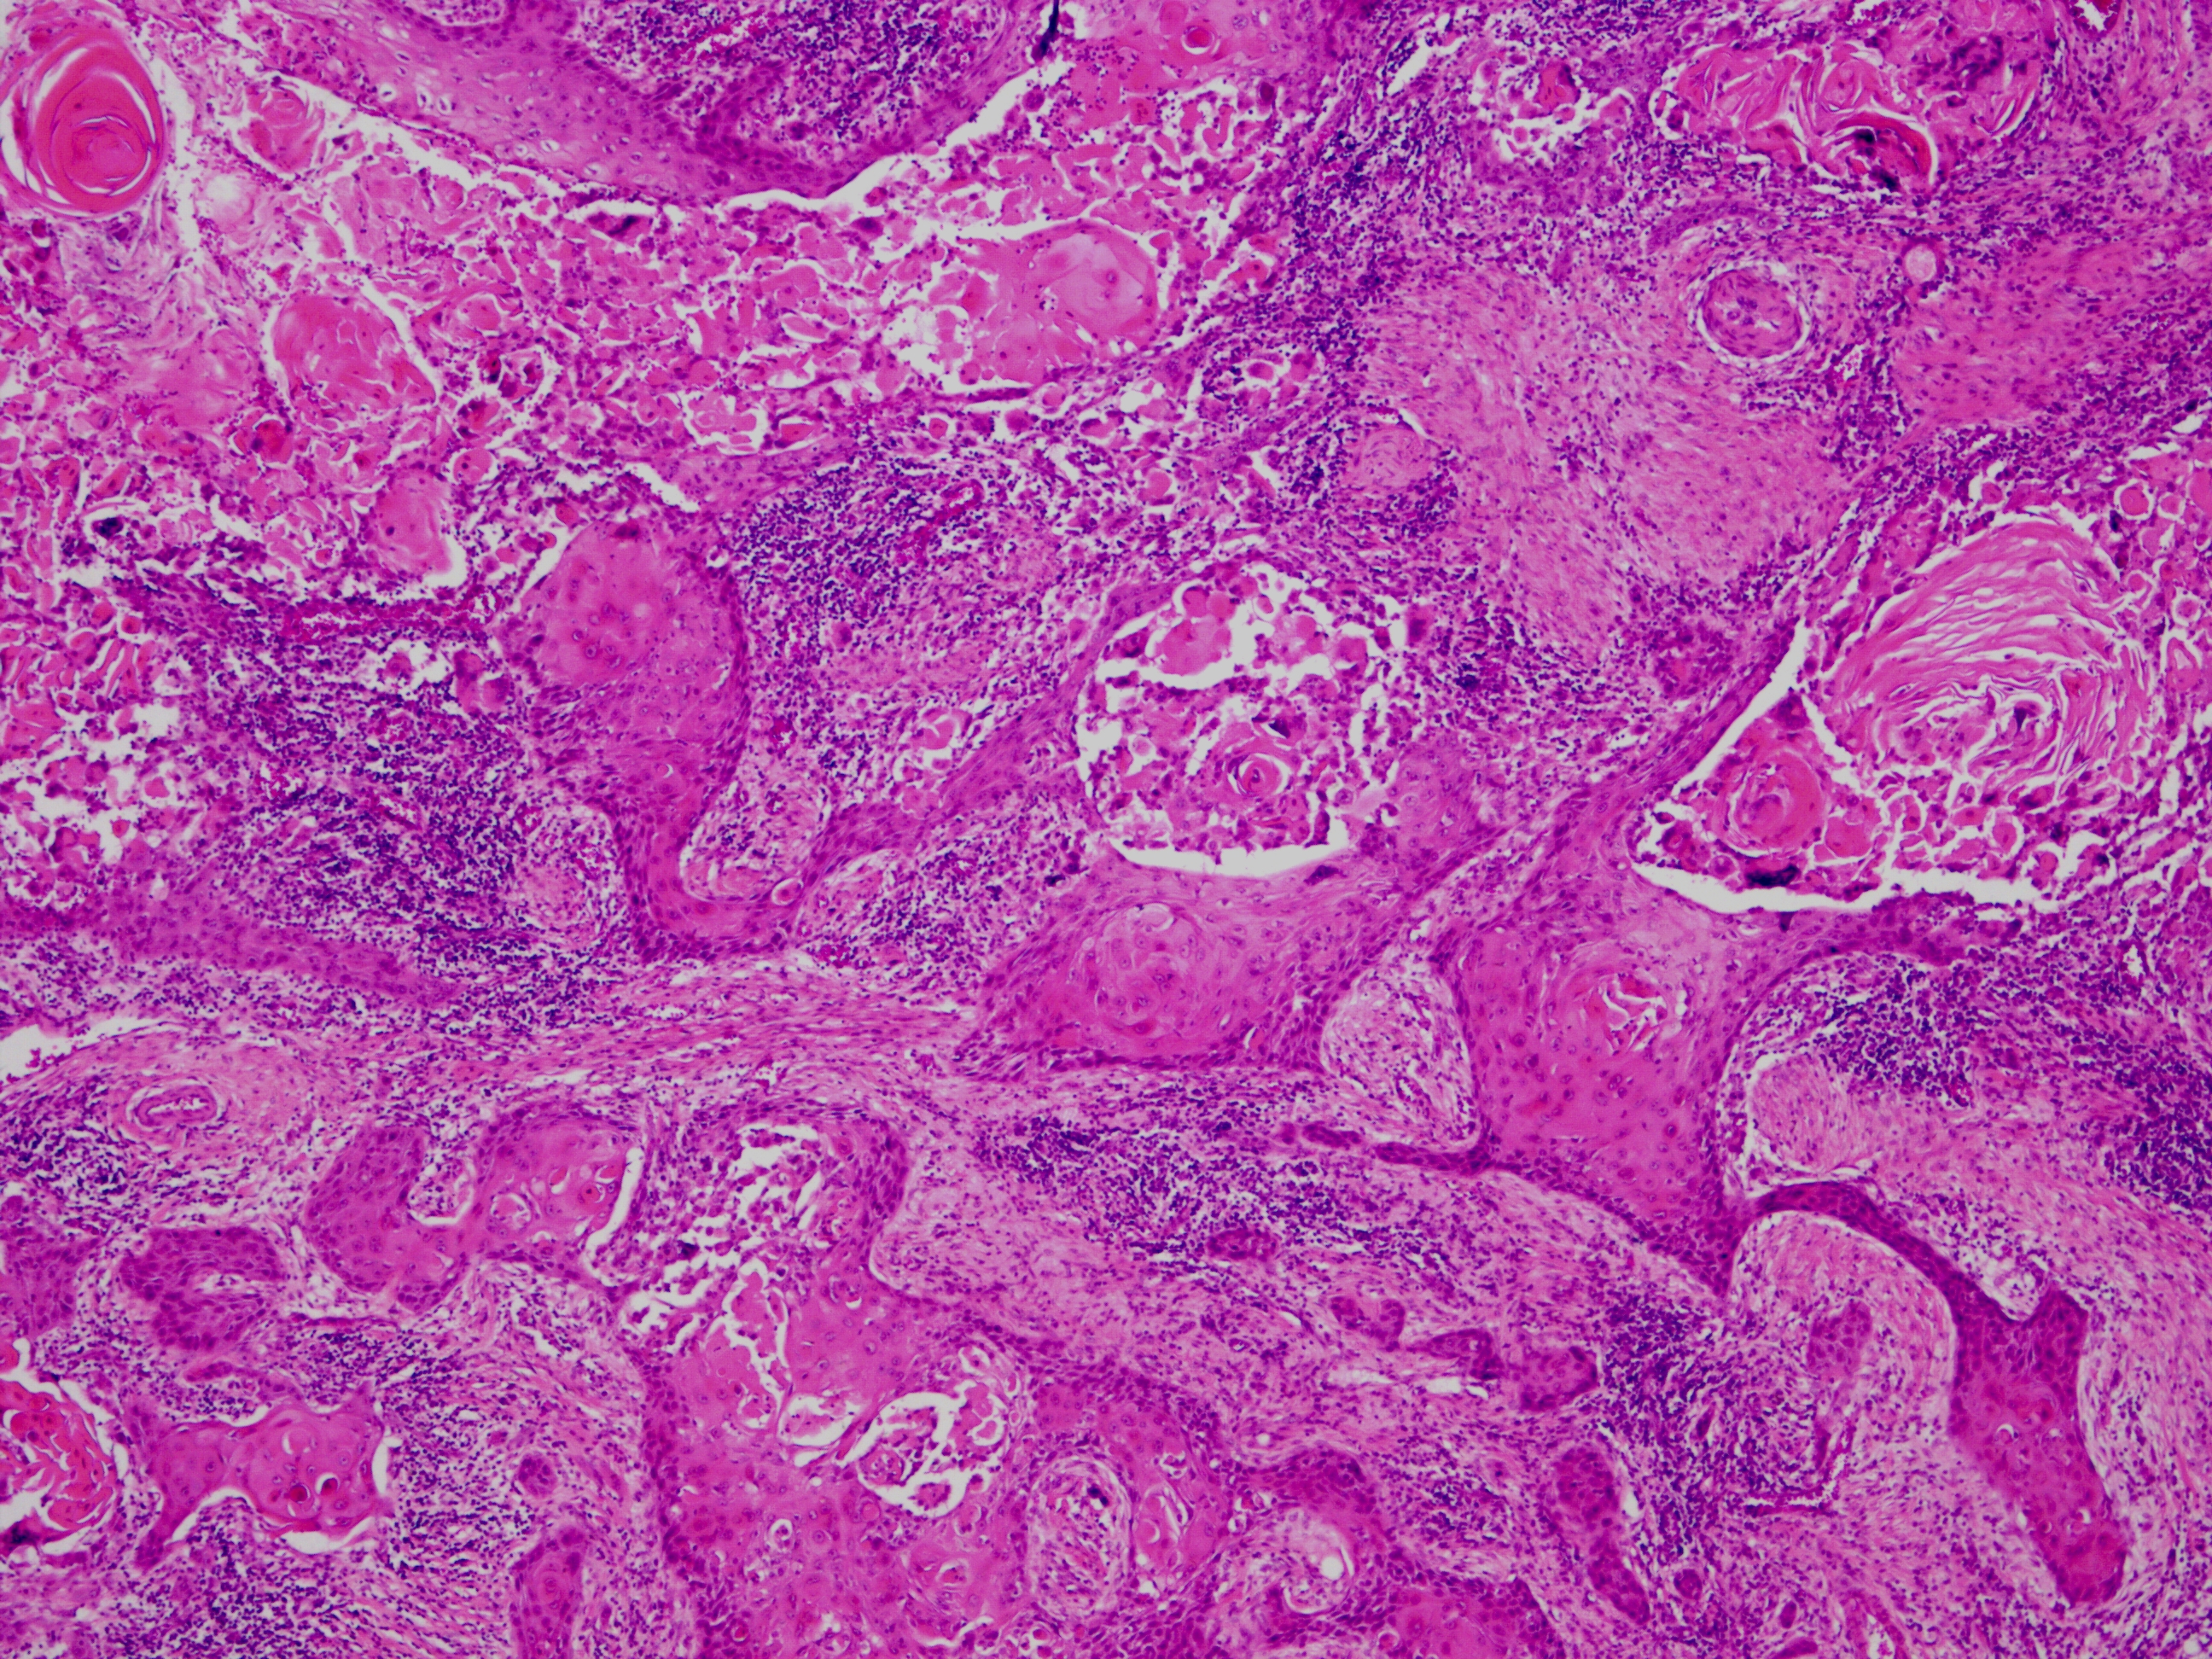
Figure 1. H&E, original magnification ×40.
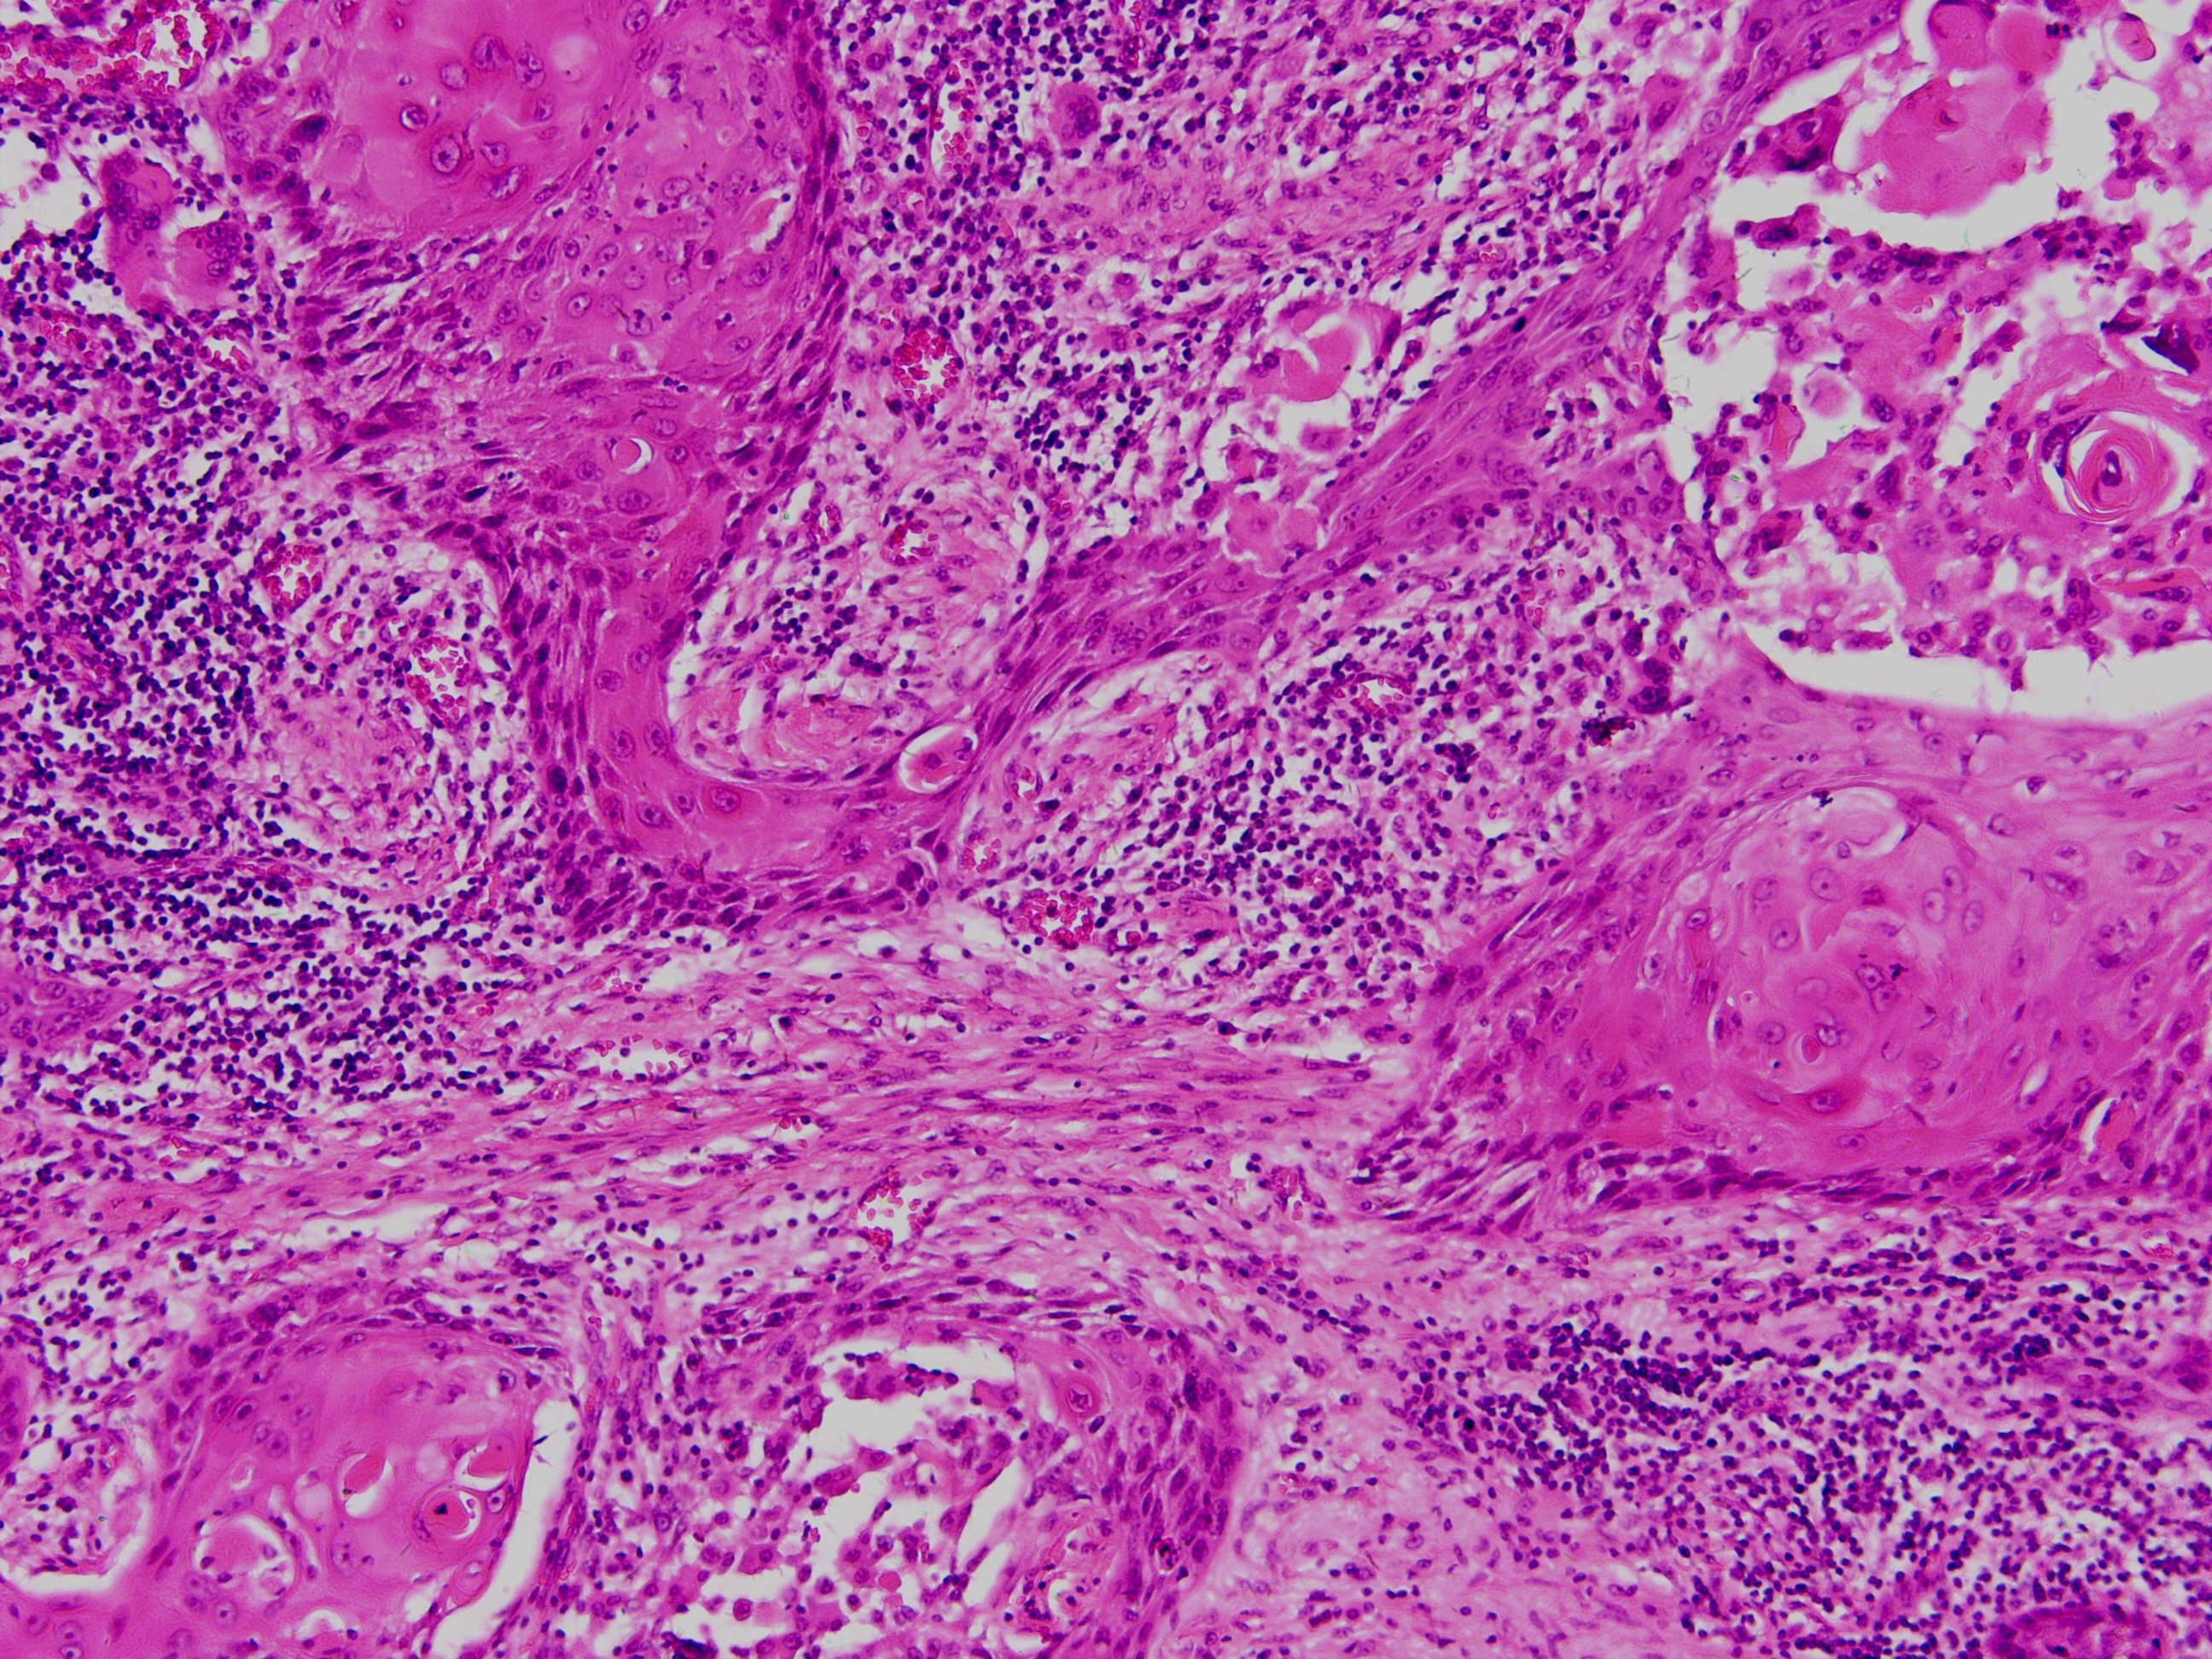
Figure 2. H&E, original magnification ×100.
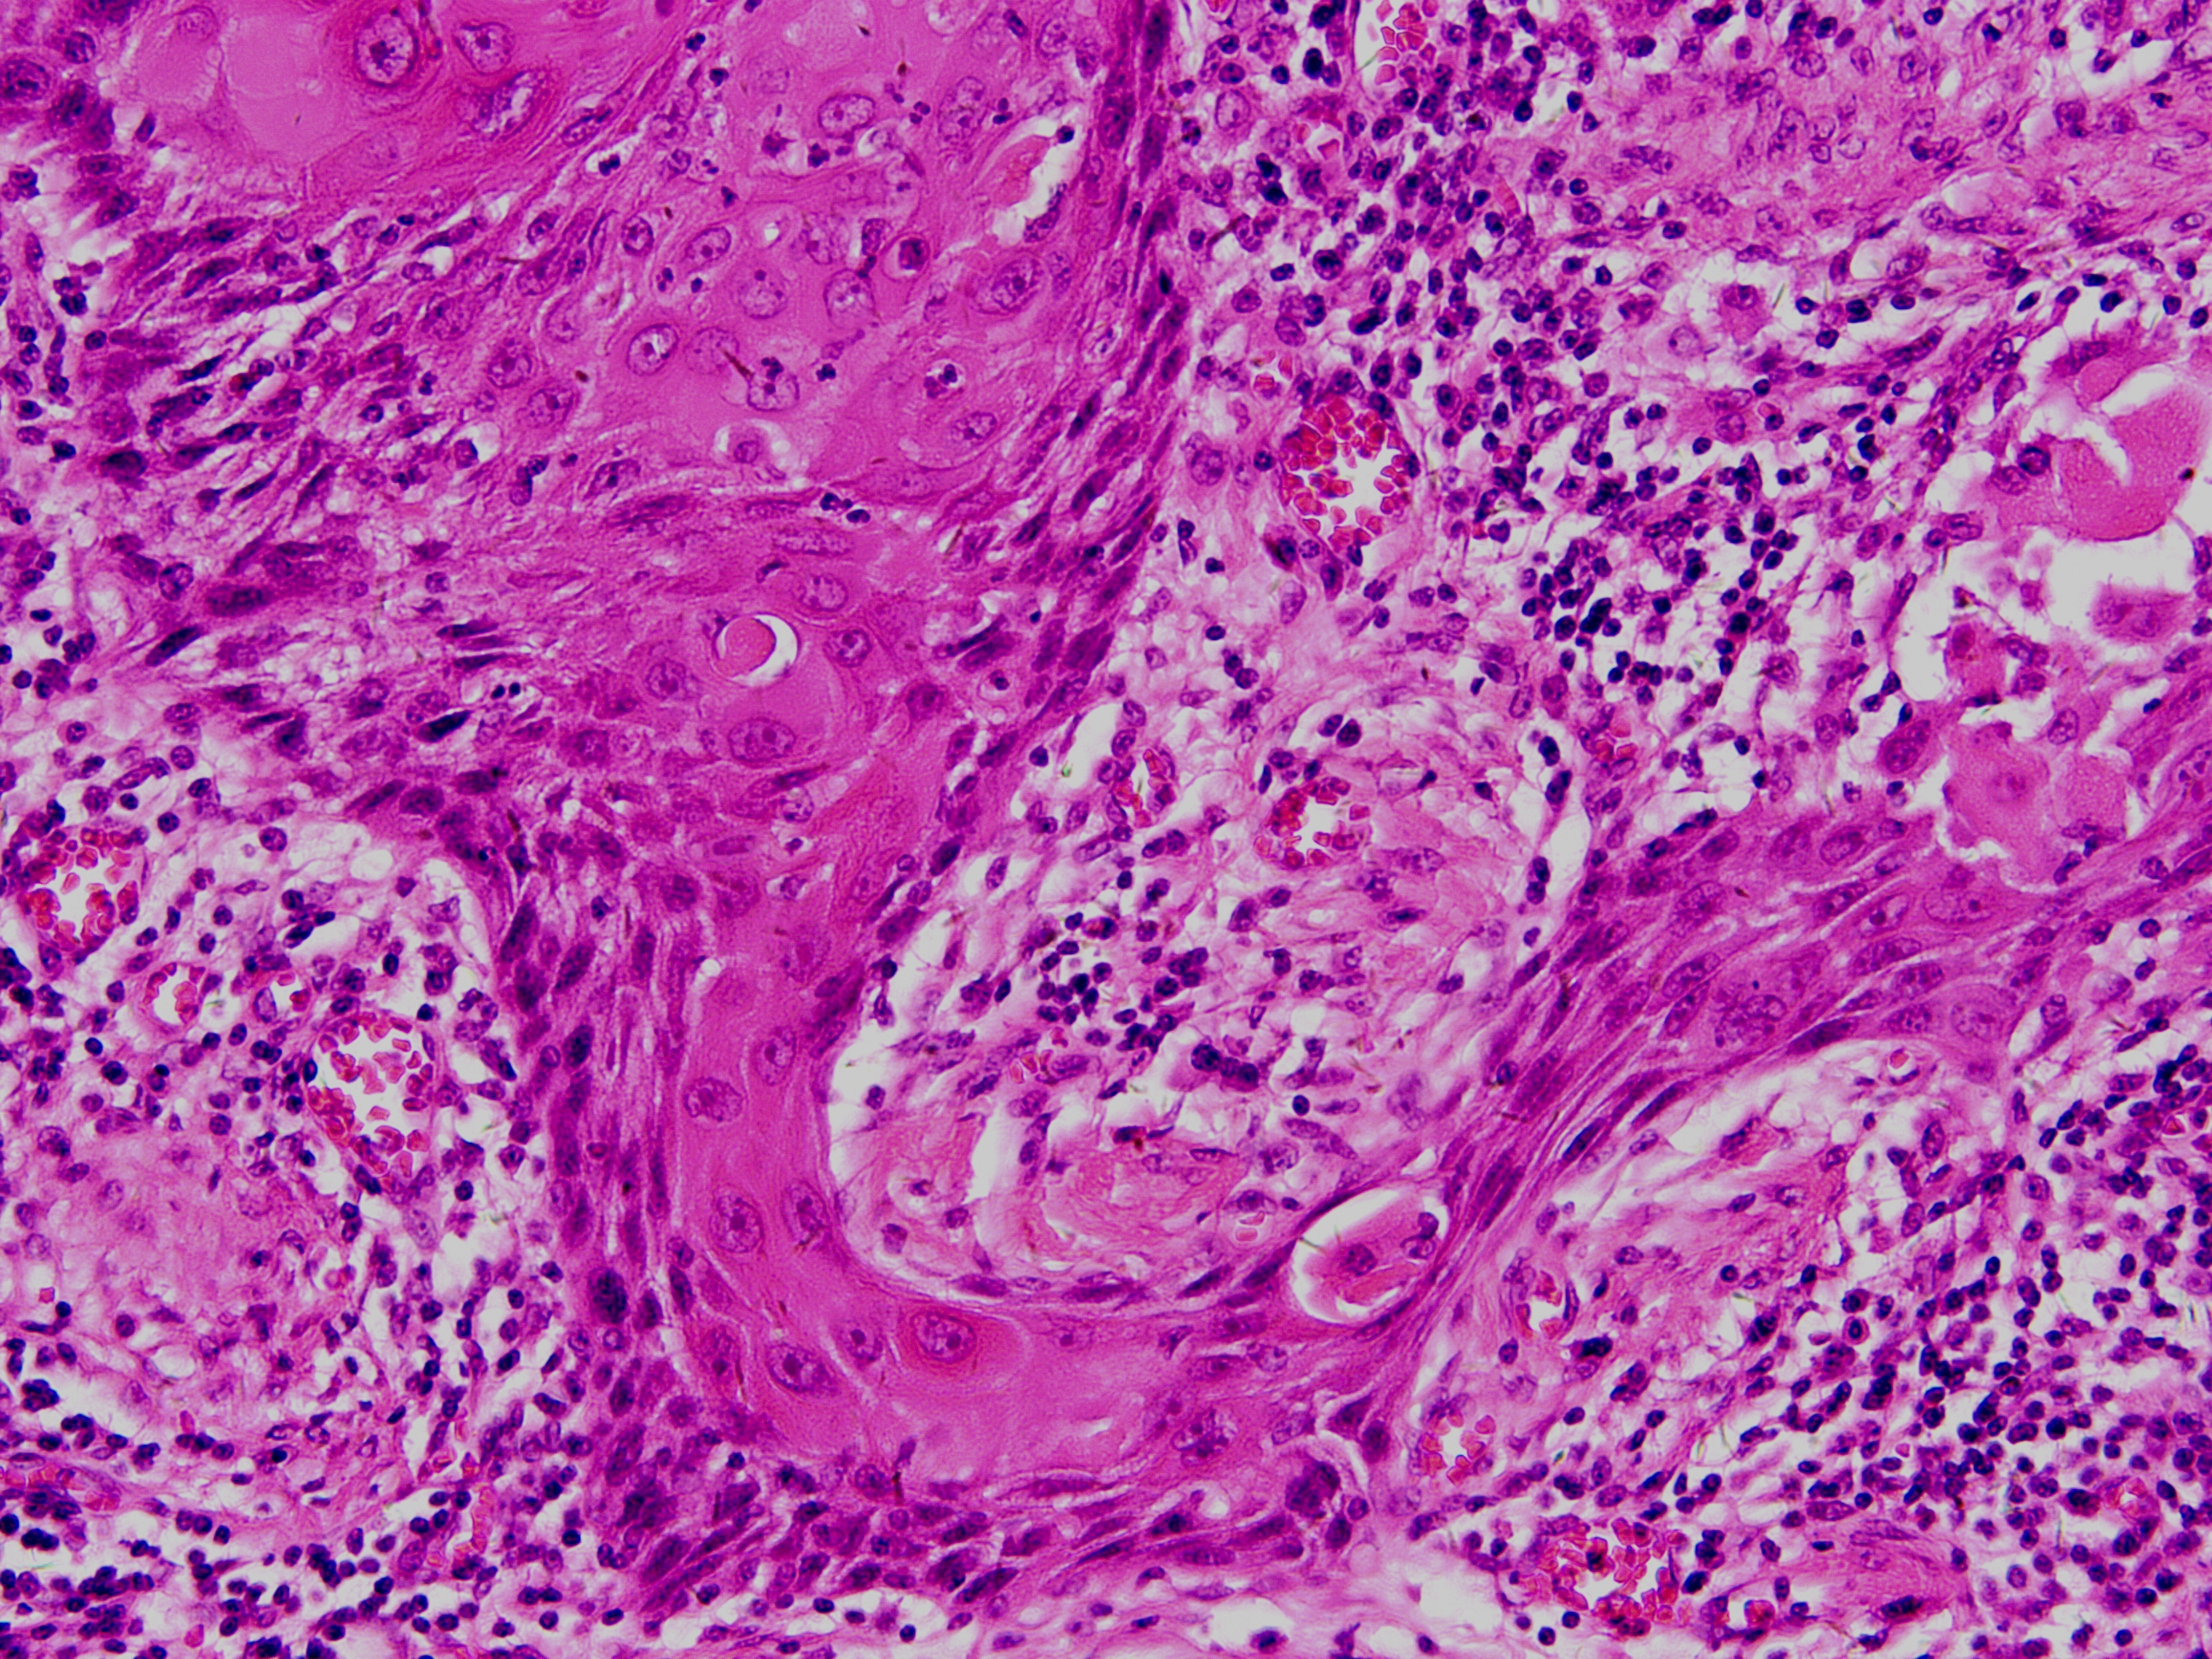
Figure 3. H&E, original magnification ×200.
Three views of one area: a lesion removed from the inner cheek, stained with H&E, showing the core of the tumor.
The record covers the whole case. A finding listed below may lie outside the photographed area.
Diagnosis: oral squamous cell carcinoma
Differentiation: well differentiated
Vascular invasion: not noted
Perineural invasion: not noted
Regional lymph node metastasis: not noted
Resection margin: negative